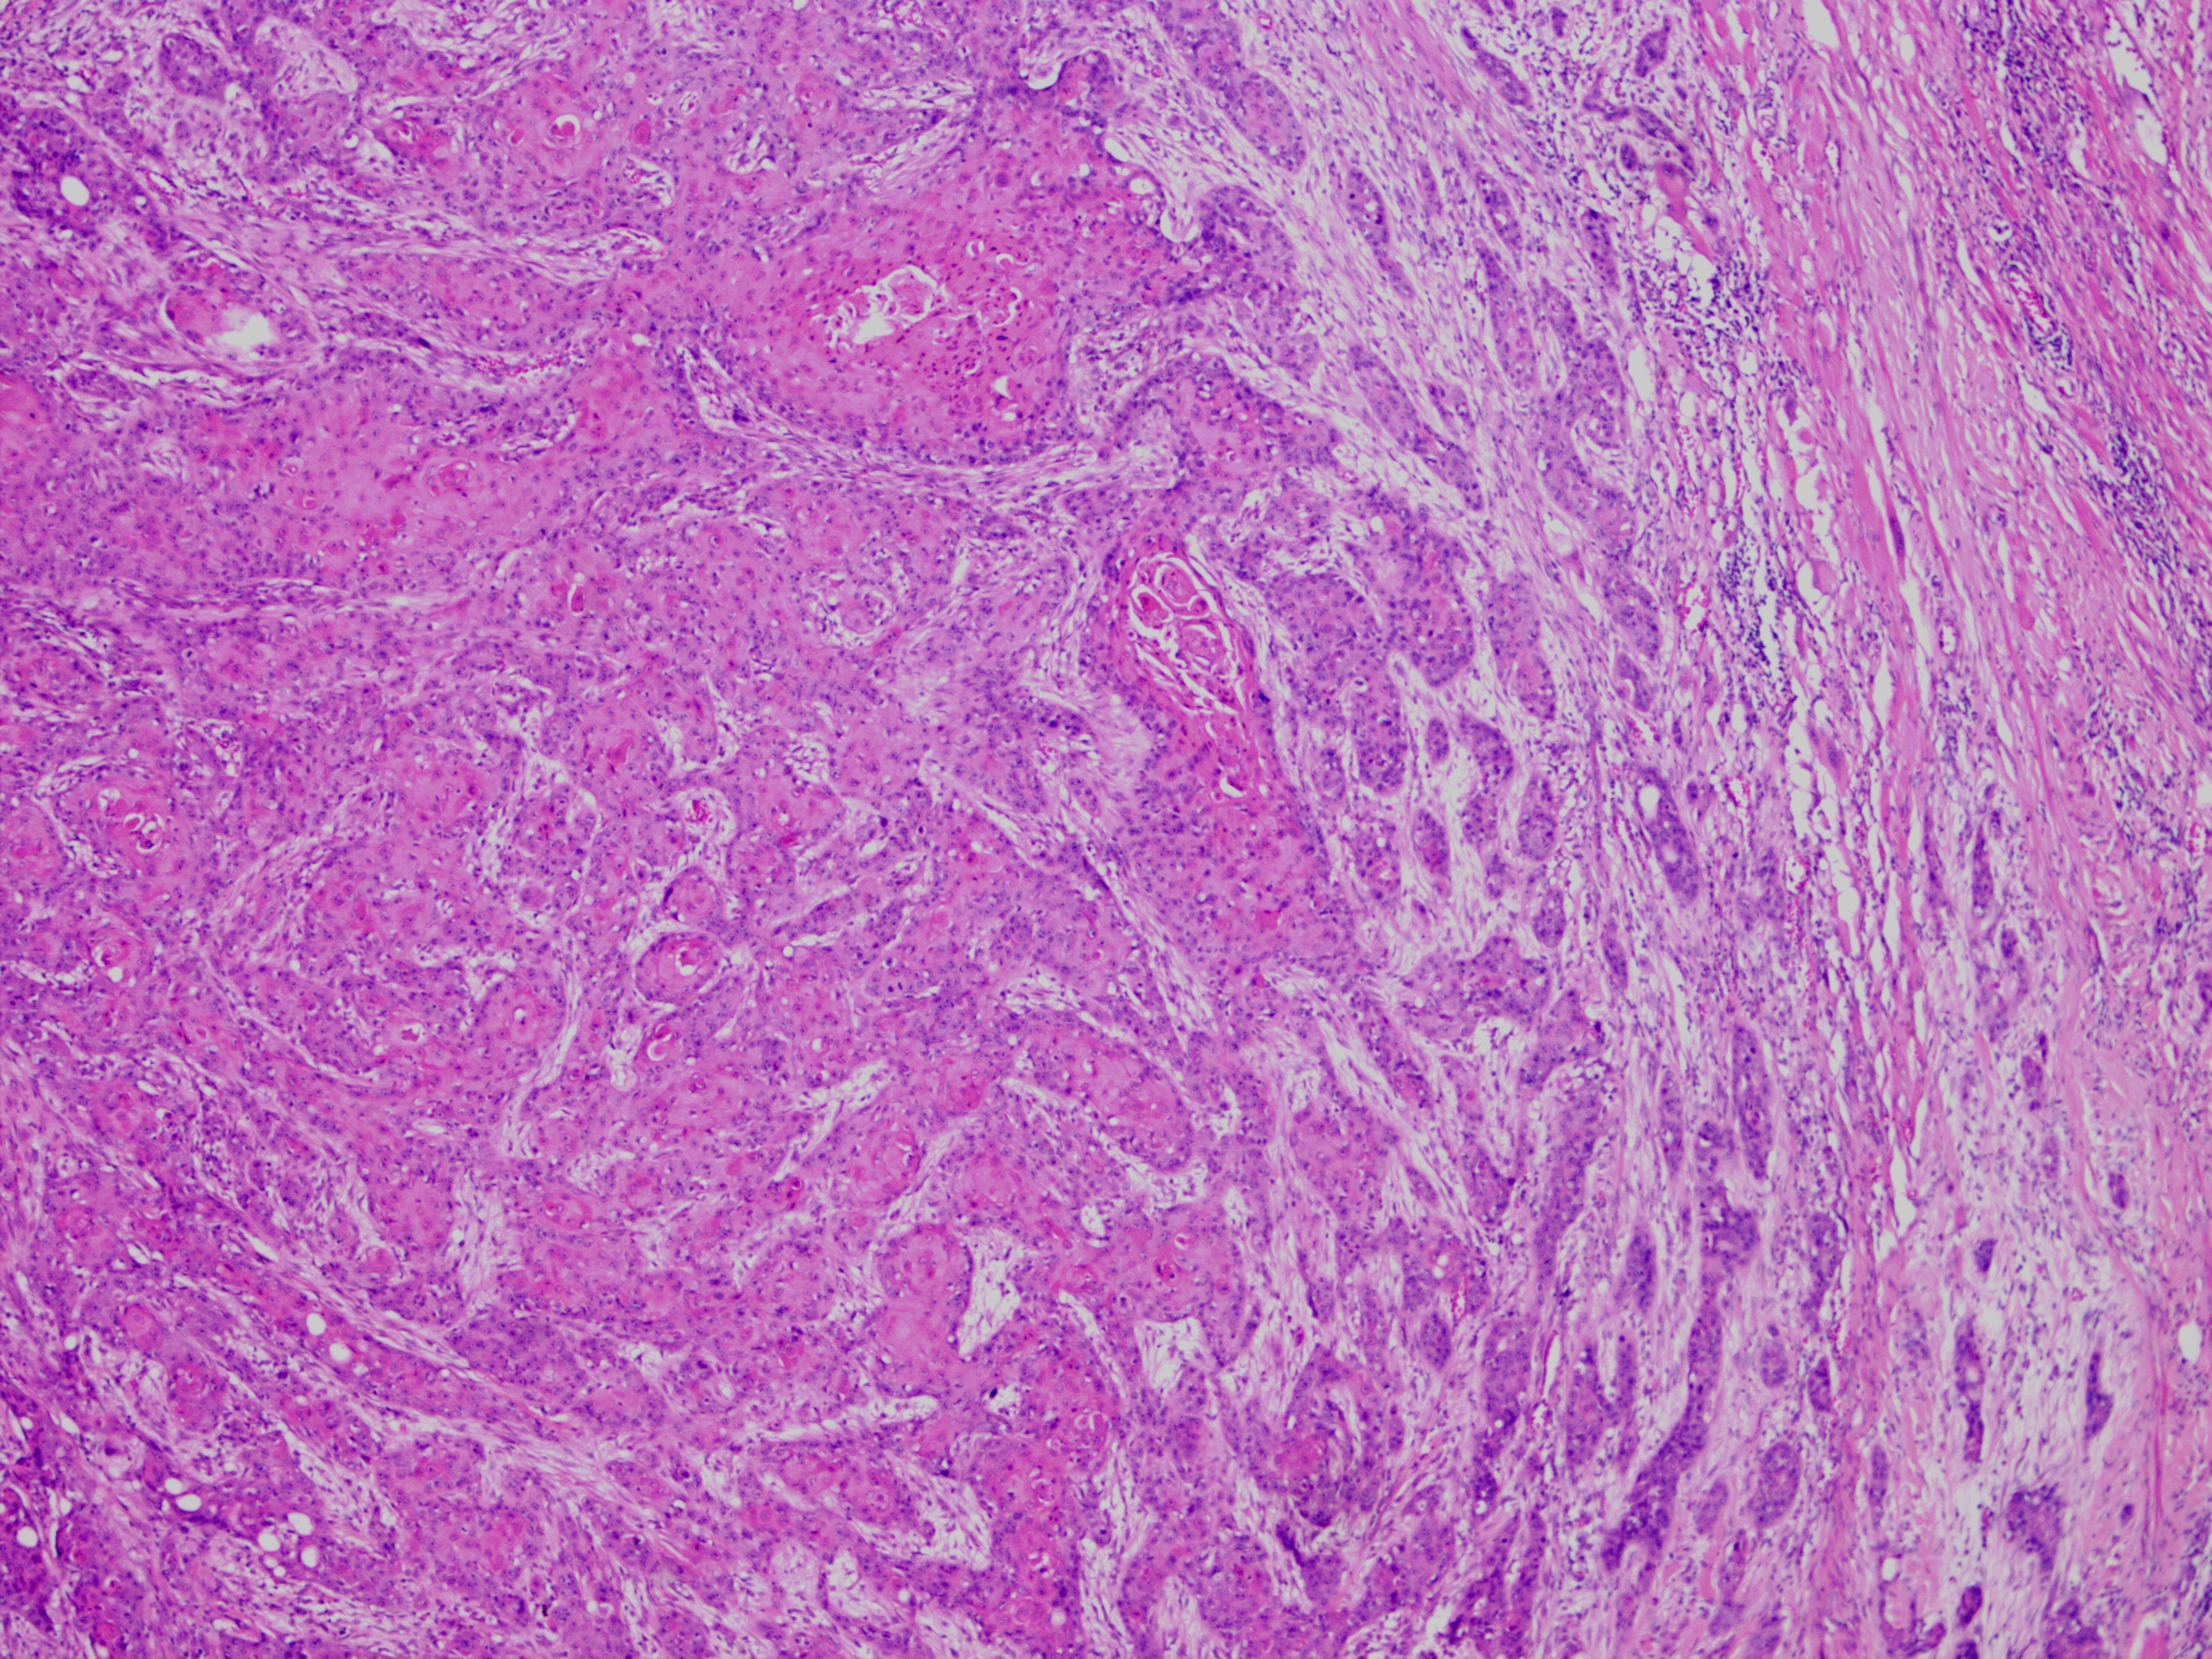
View 1: total magnification 40×.
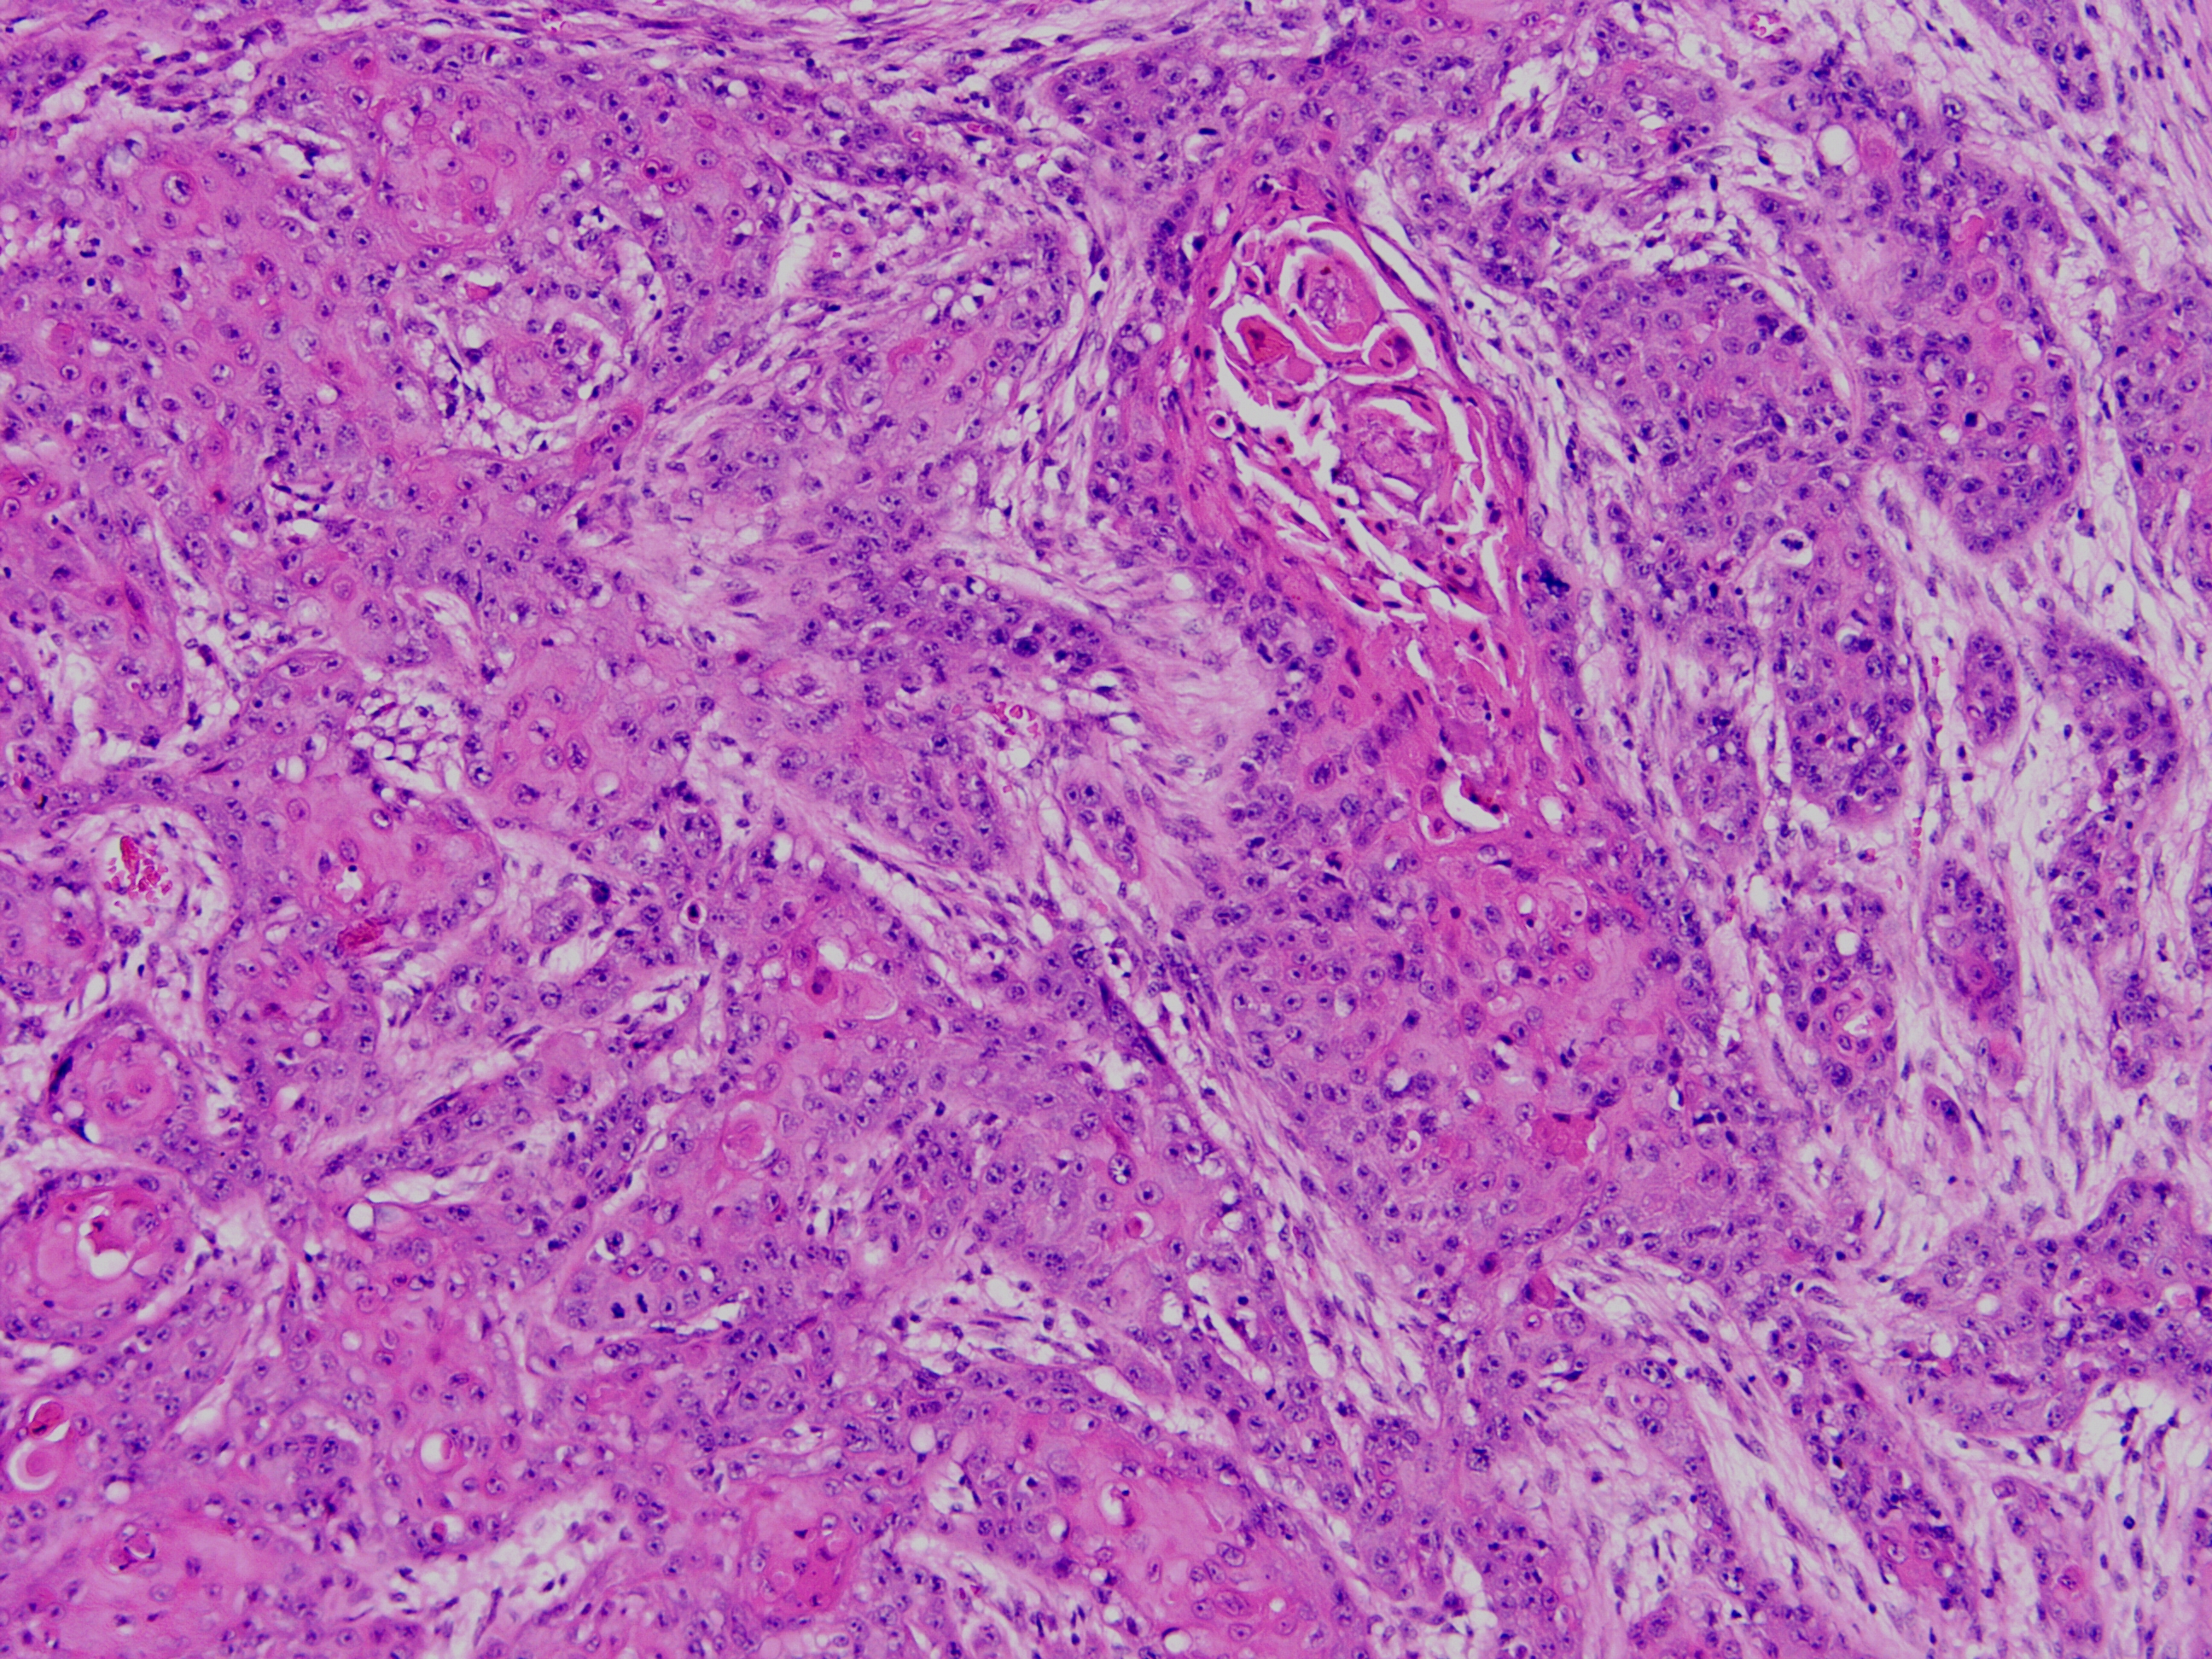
View 2: total magnification 100×.
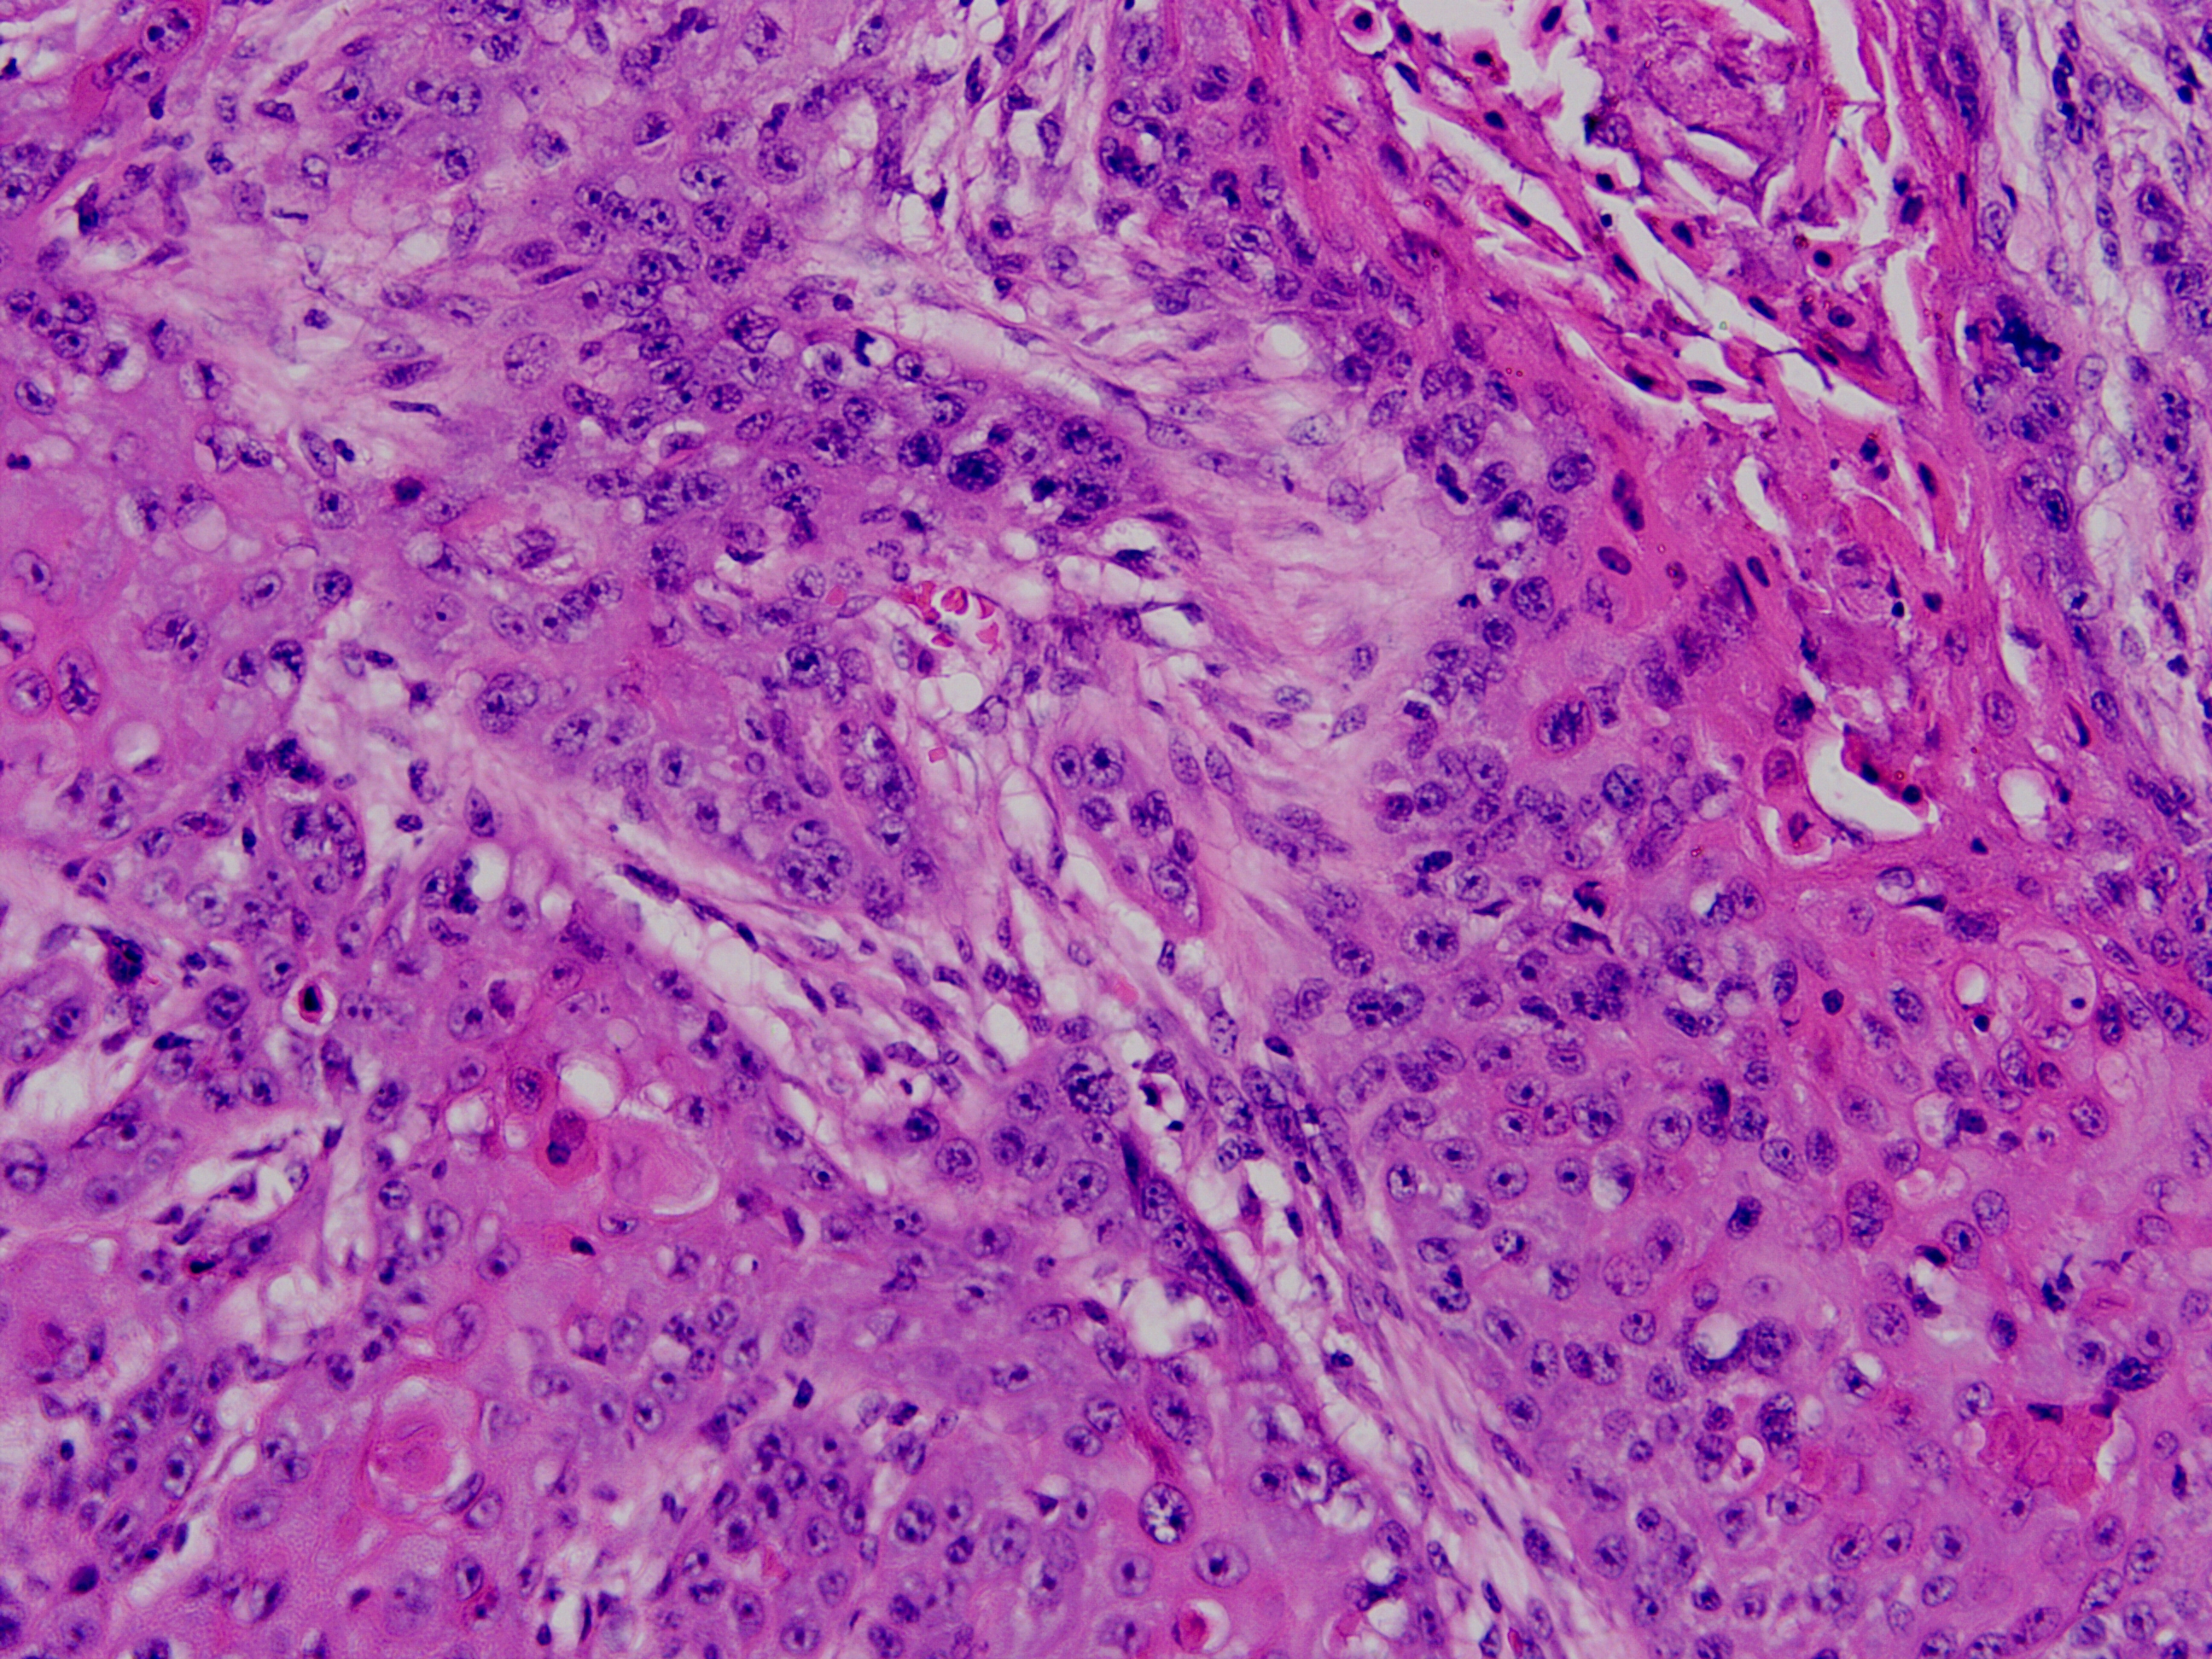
View 3: total magnification 200×.
Hematoxylin and eosin section from the buccal mucosa, with the center of the lesion photographed through the microscope.
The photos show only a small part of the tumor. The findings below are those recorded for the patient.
Diagnosis: oral squamous cell carcinoma
Differentiation: moderately differentiated
Perineural invasion: yes
Vascular invasion: none recorded
Lymph node metastasis: yes
Resection margin: negative